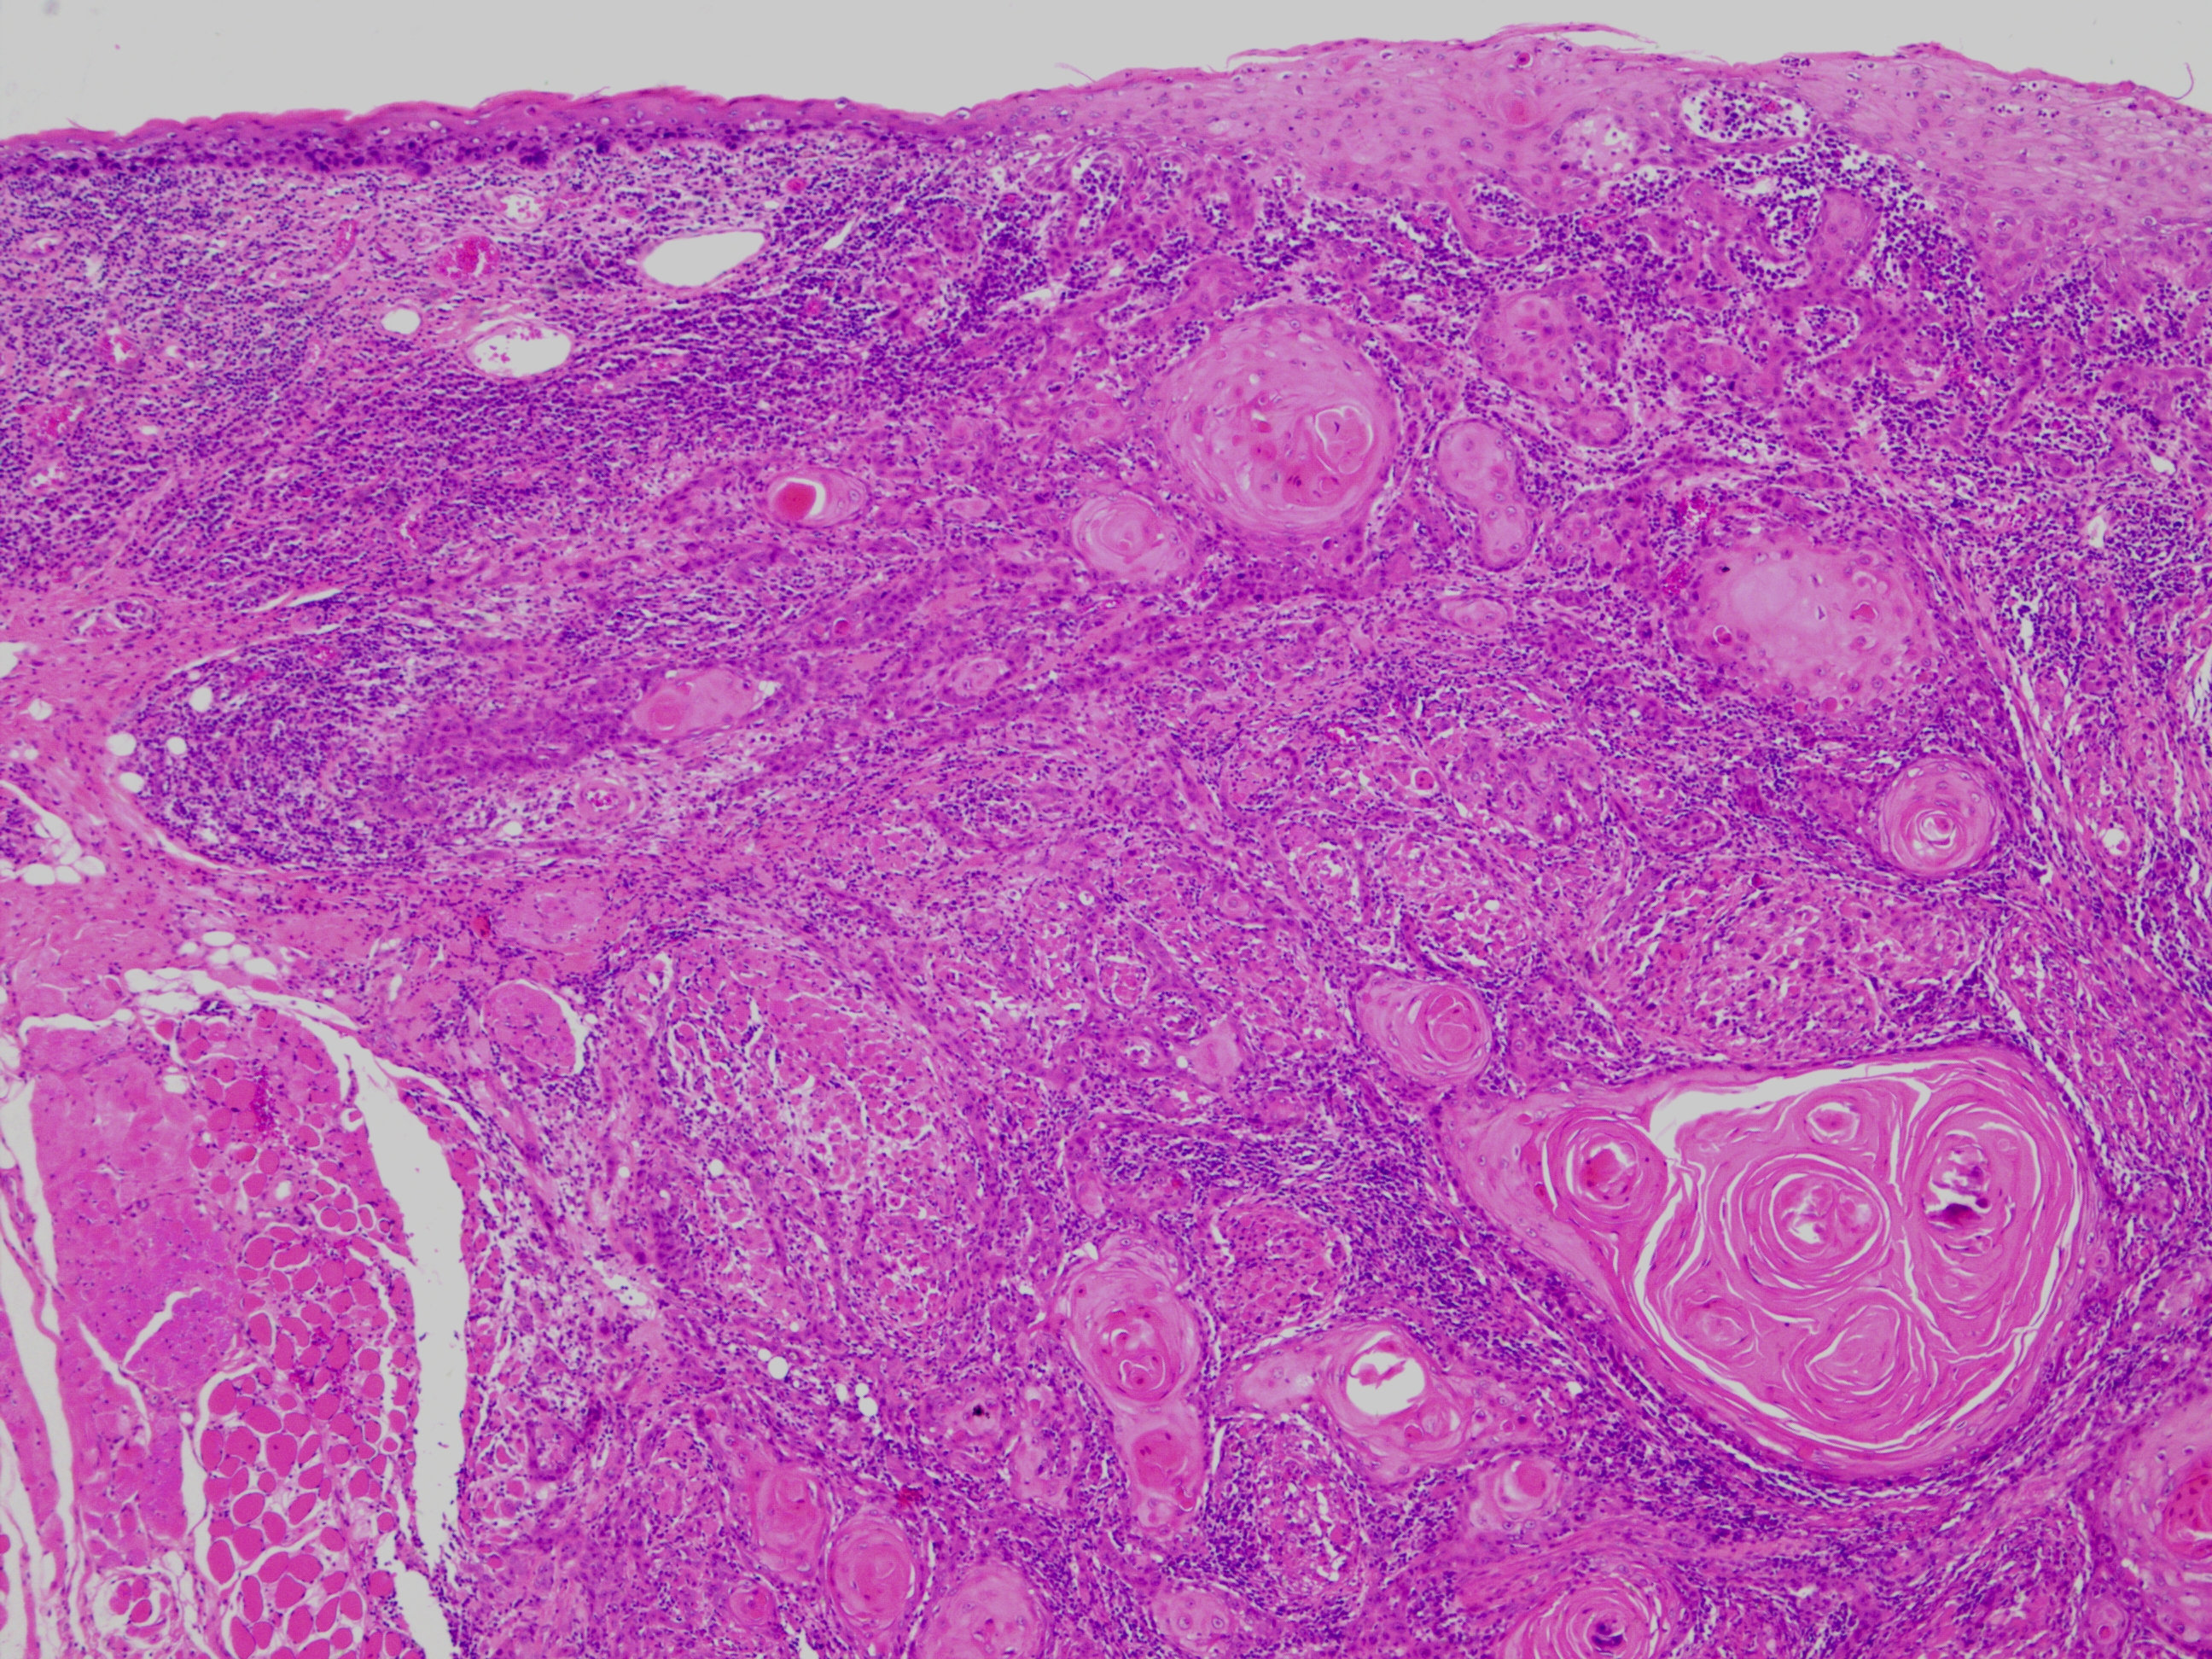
Image 1: H&E stain, ×40.
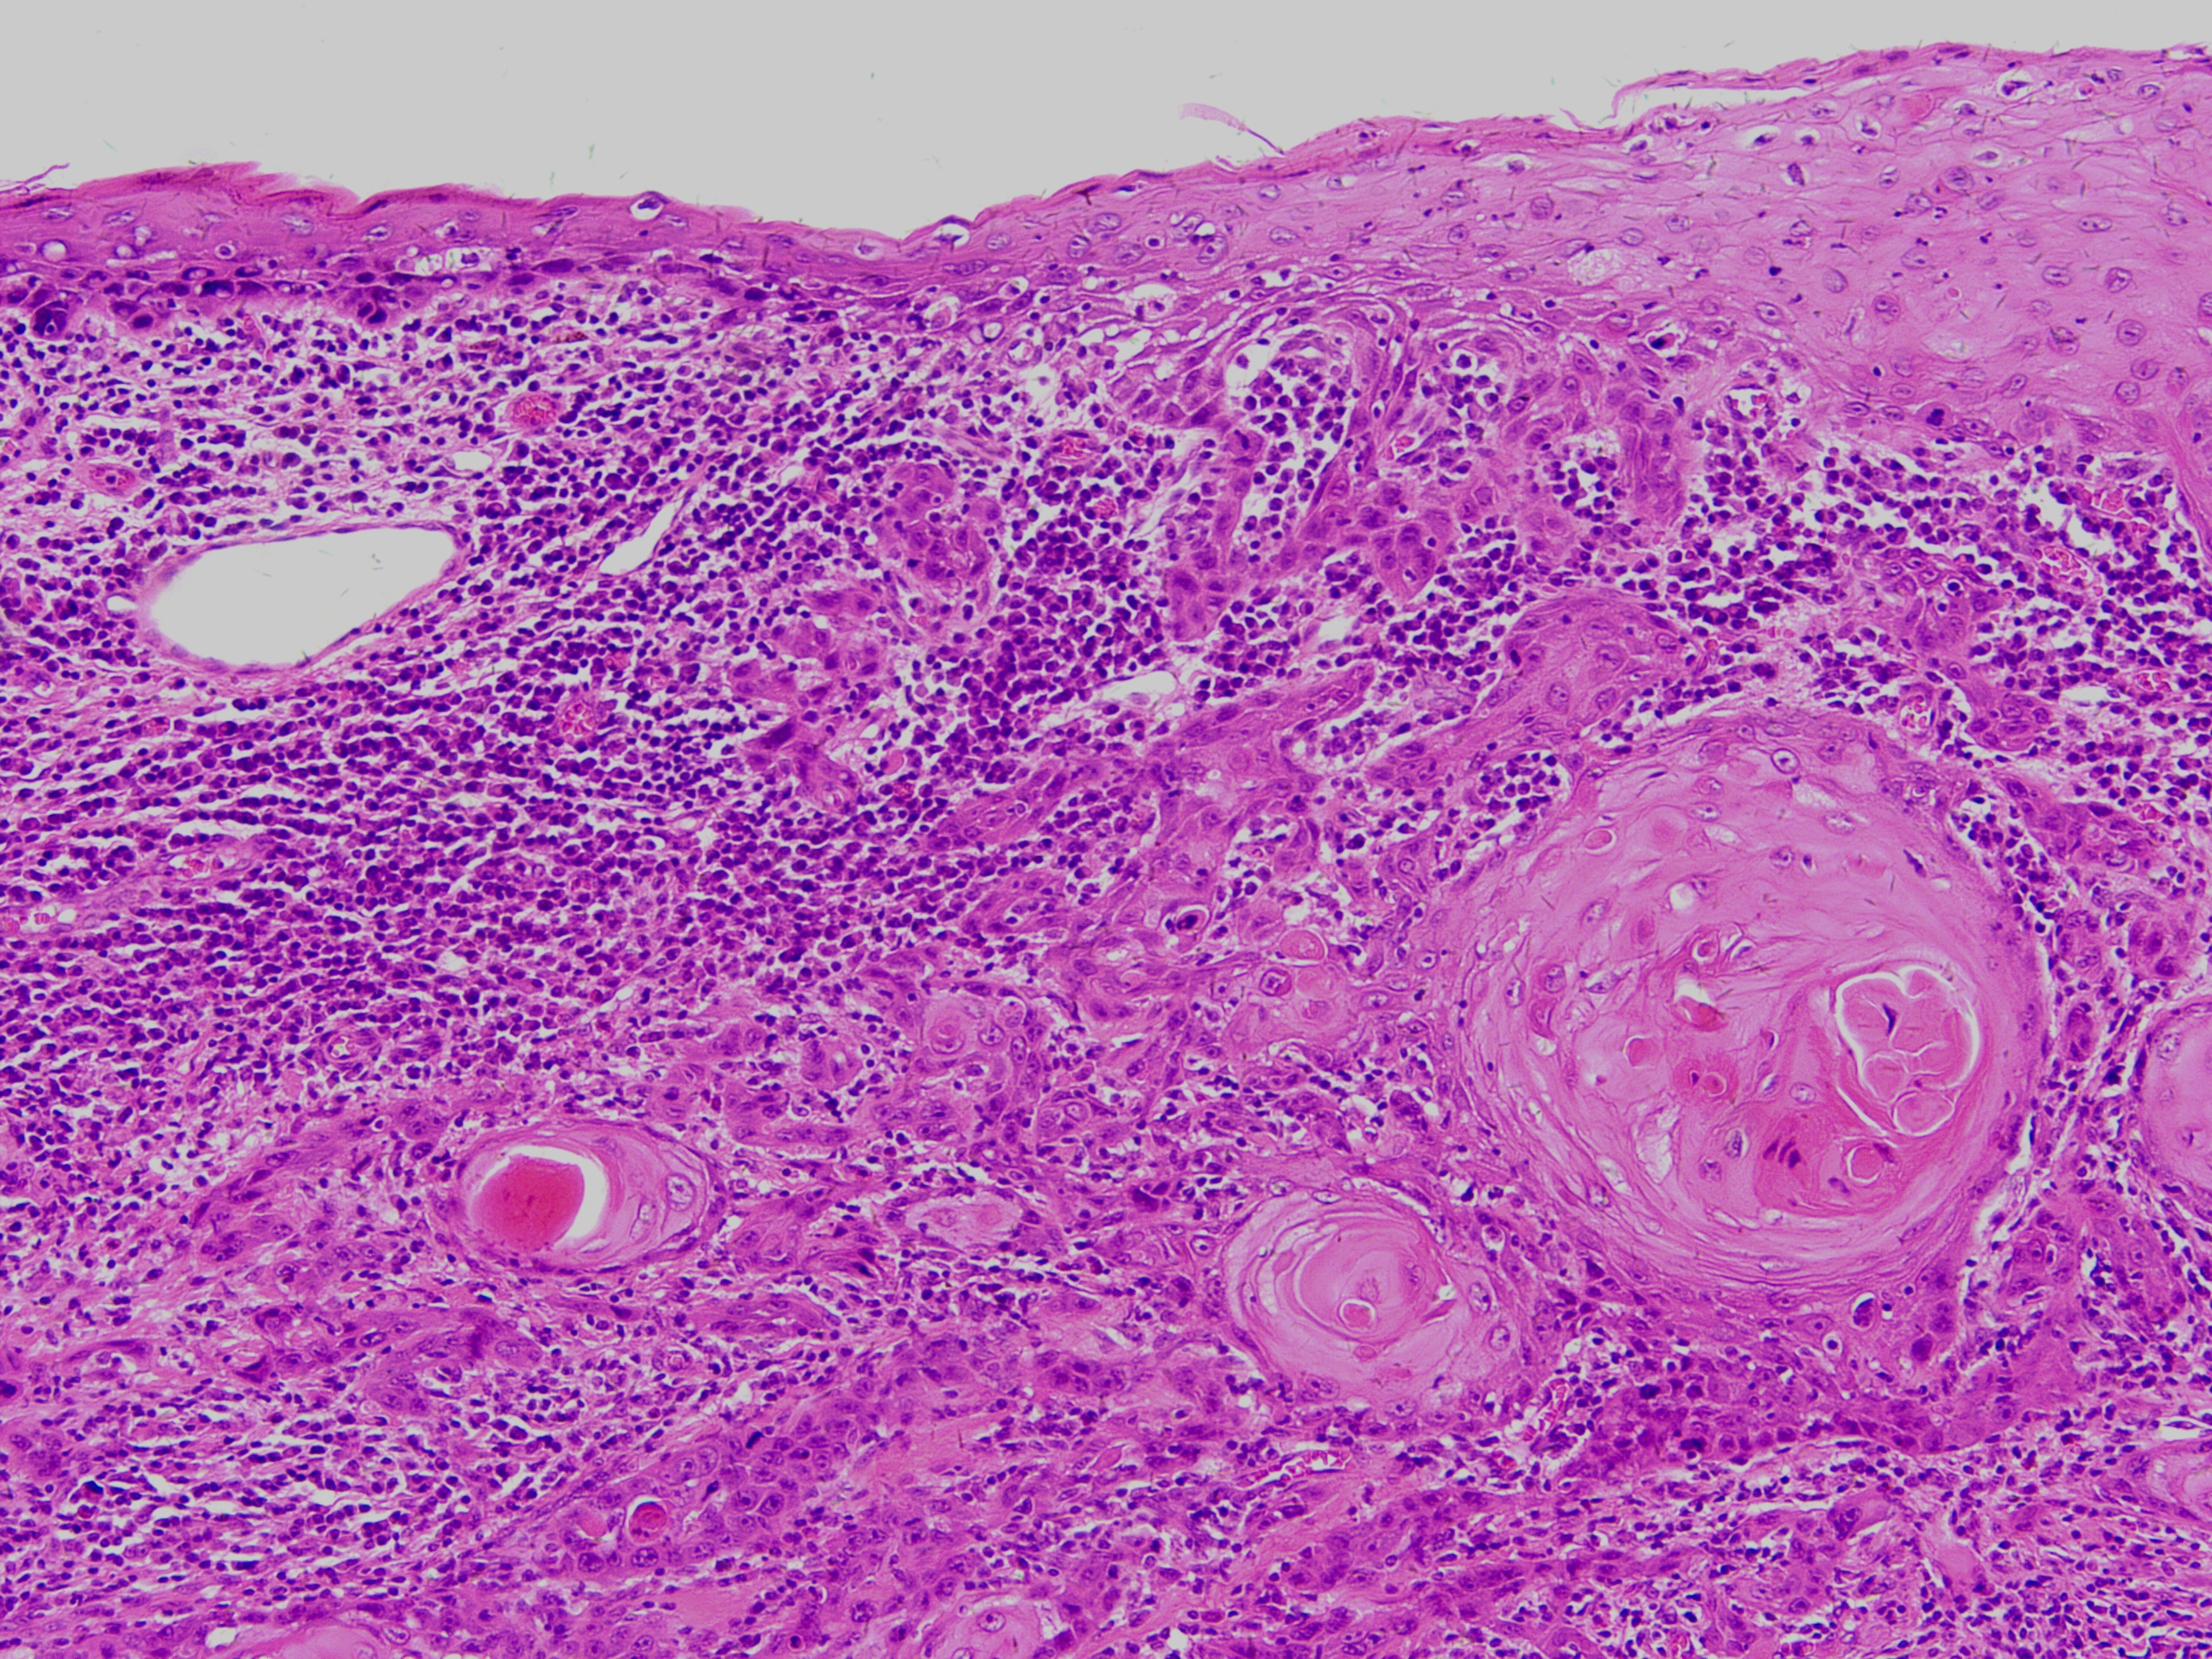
Image 2: H&E stain, ×100.
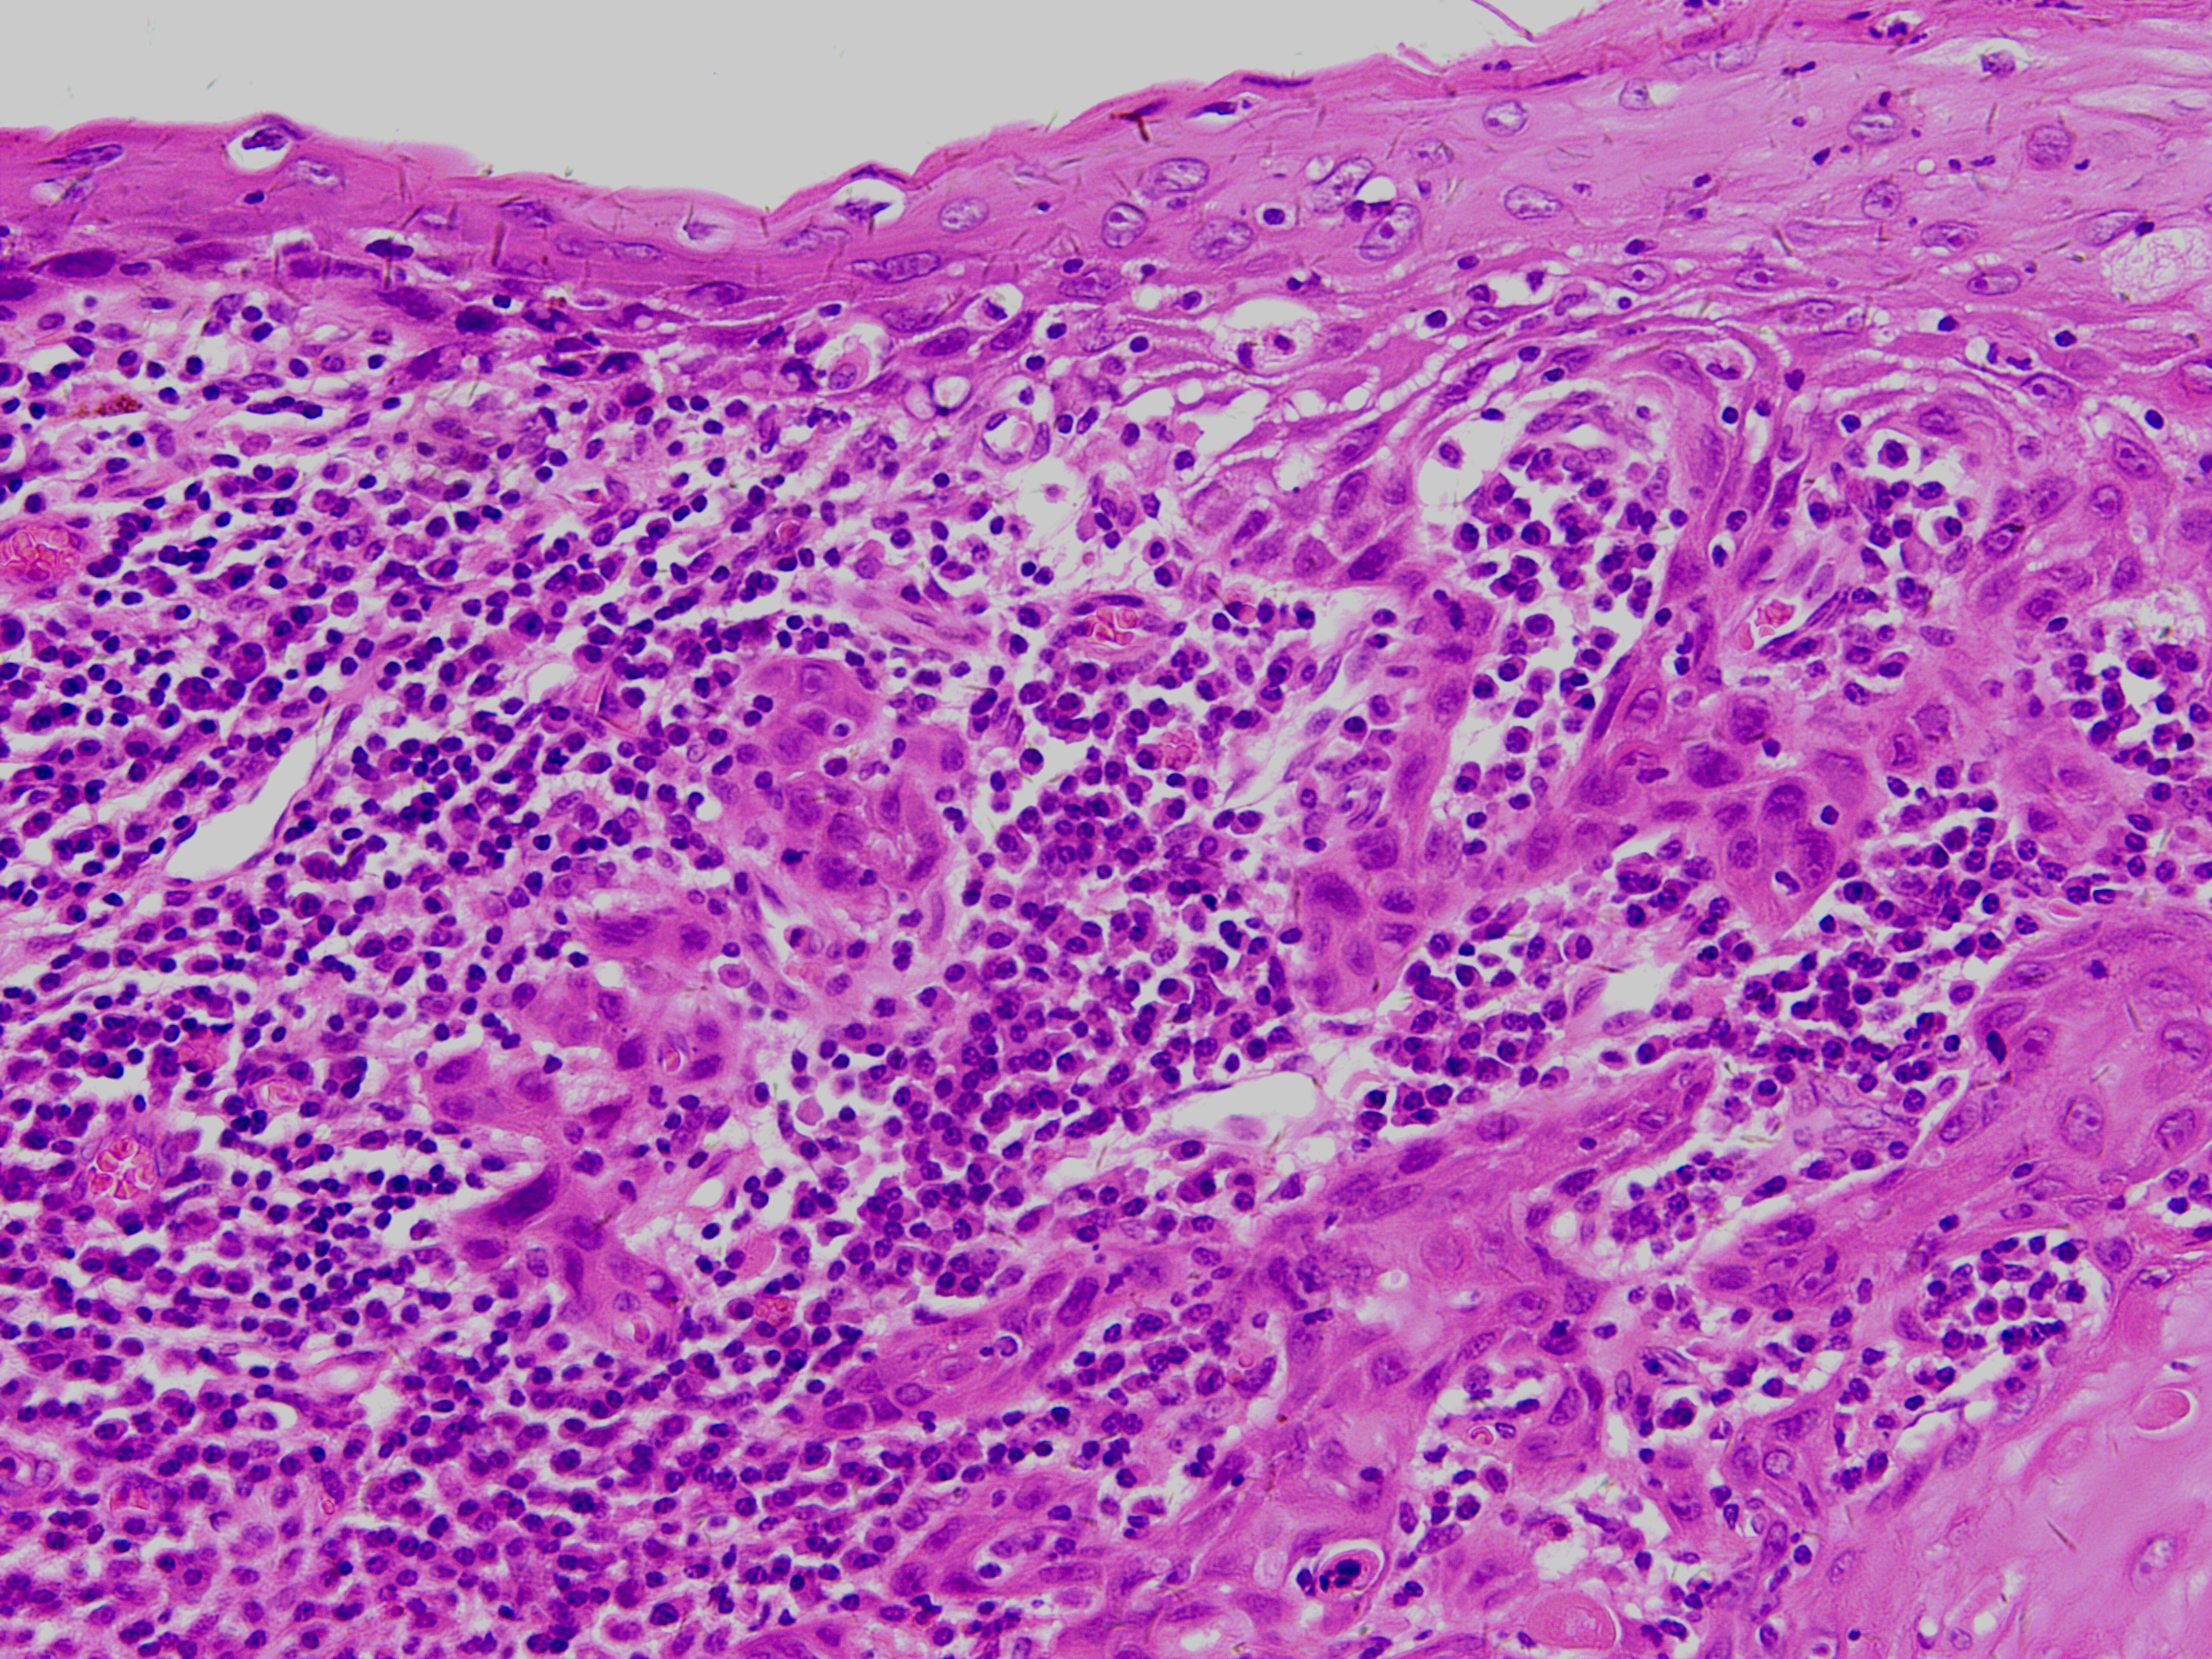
Image 3: H&E stain, ×200.
Light microscopy, hematoxylin and eosin stain, tissue from the tongue. In view is the tumor.
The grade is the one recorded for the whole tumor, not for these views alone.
The tumor was diagnosed as moderately differentiated squamous cell carcinoma of the tongue.